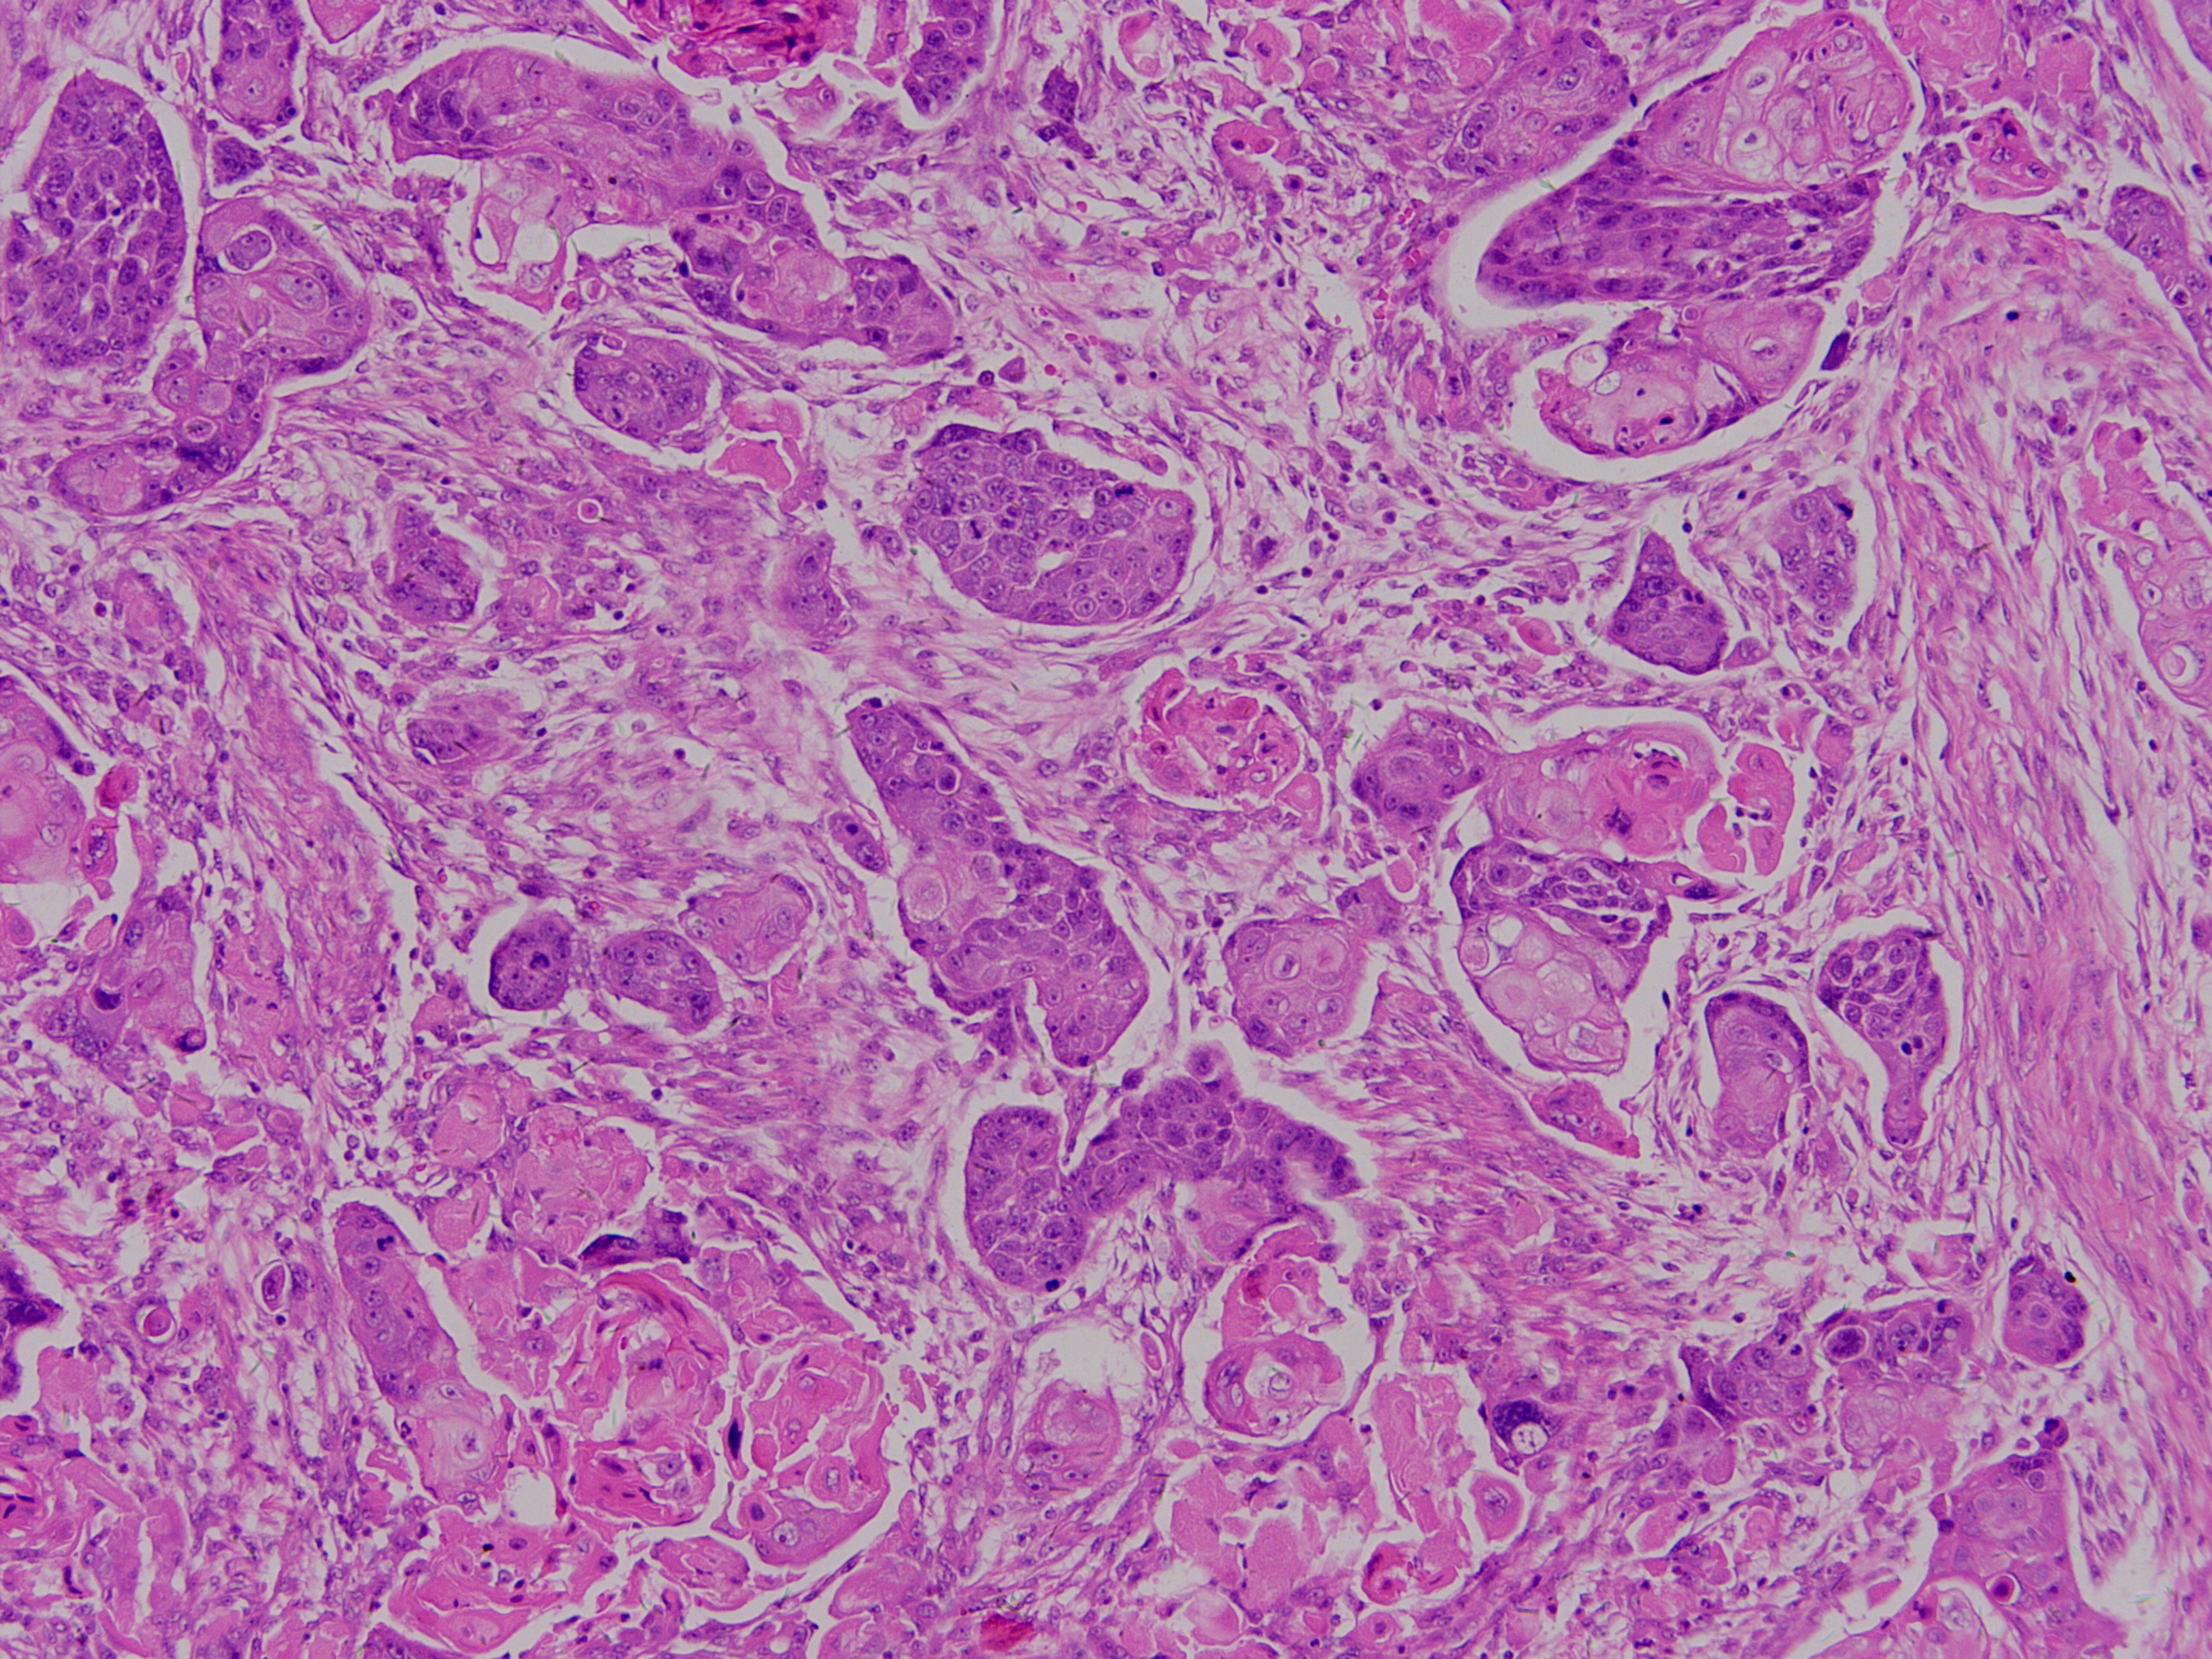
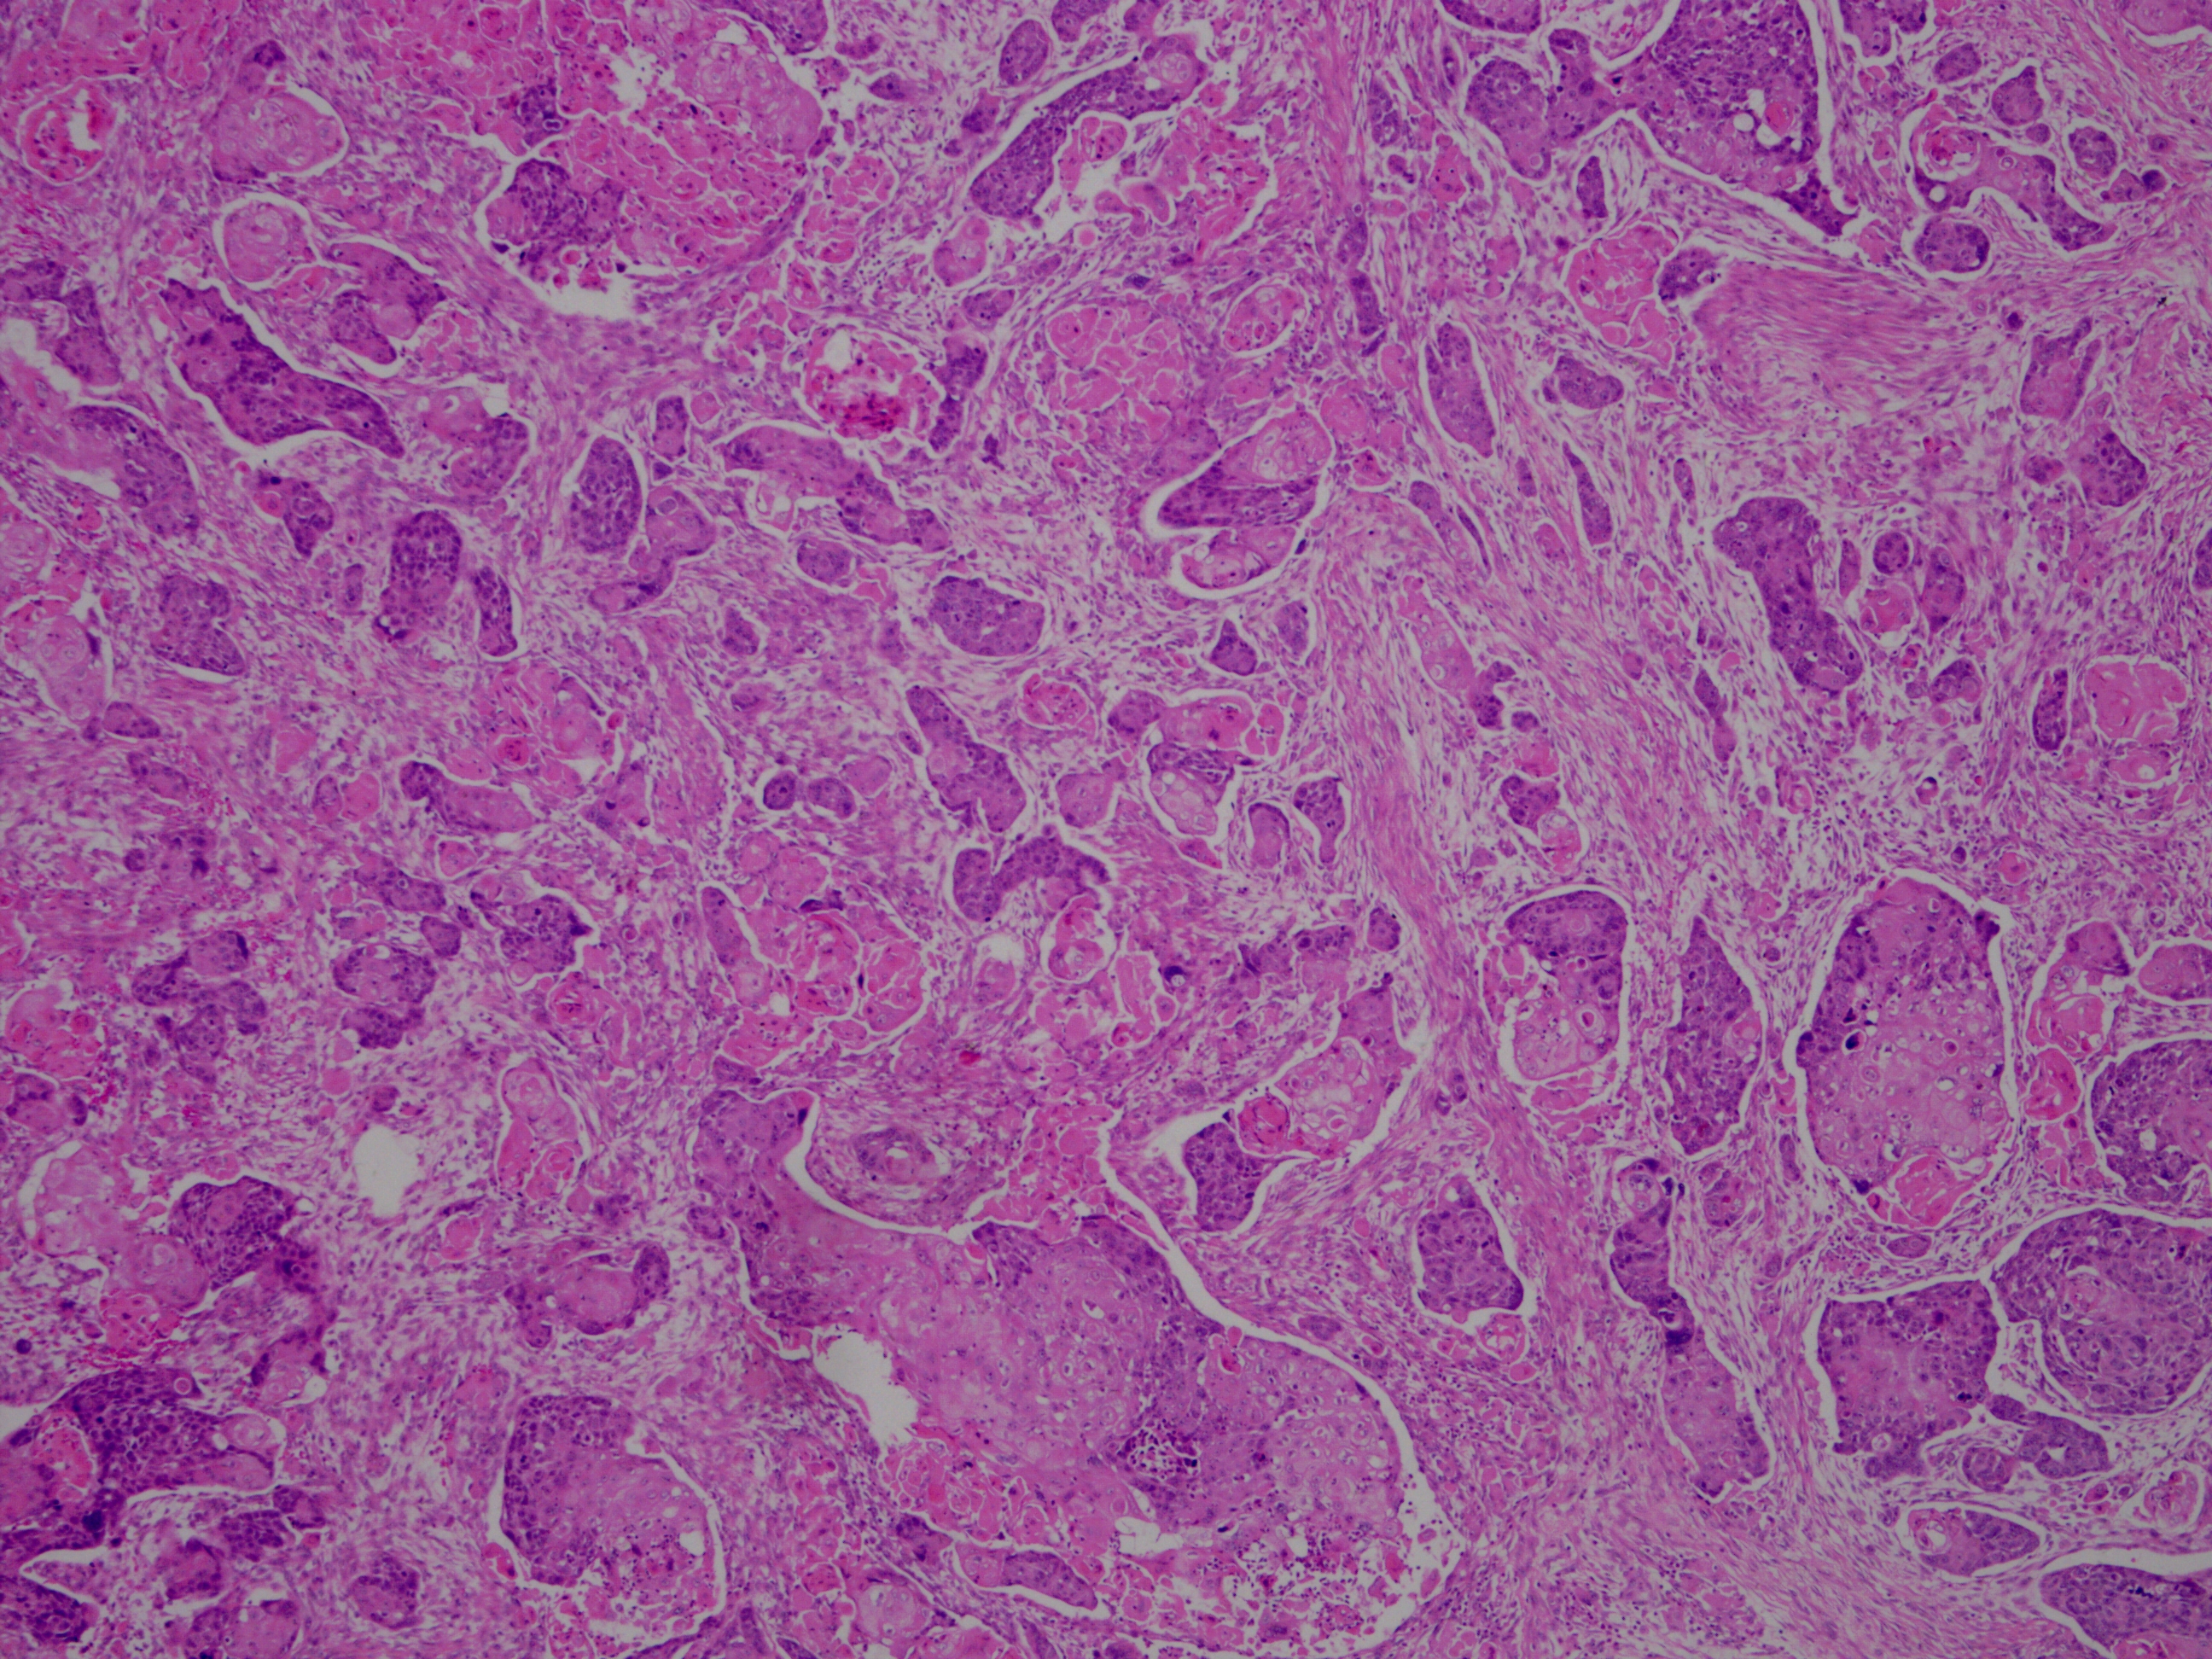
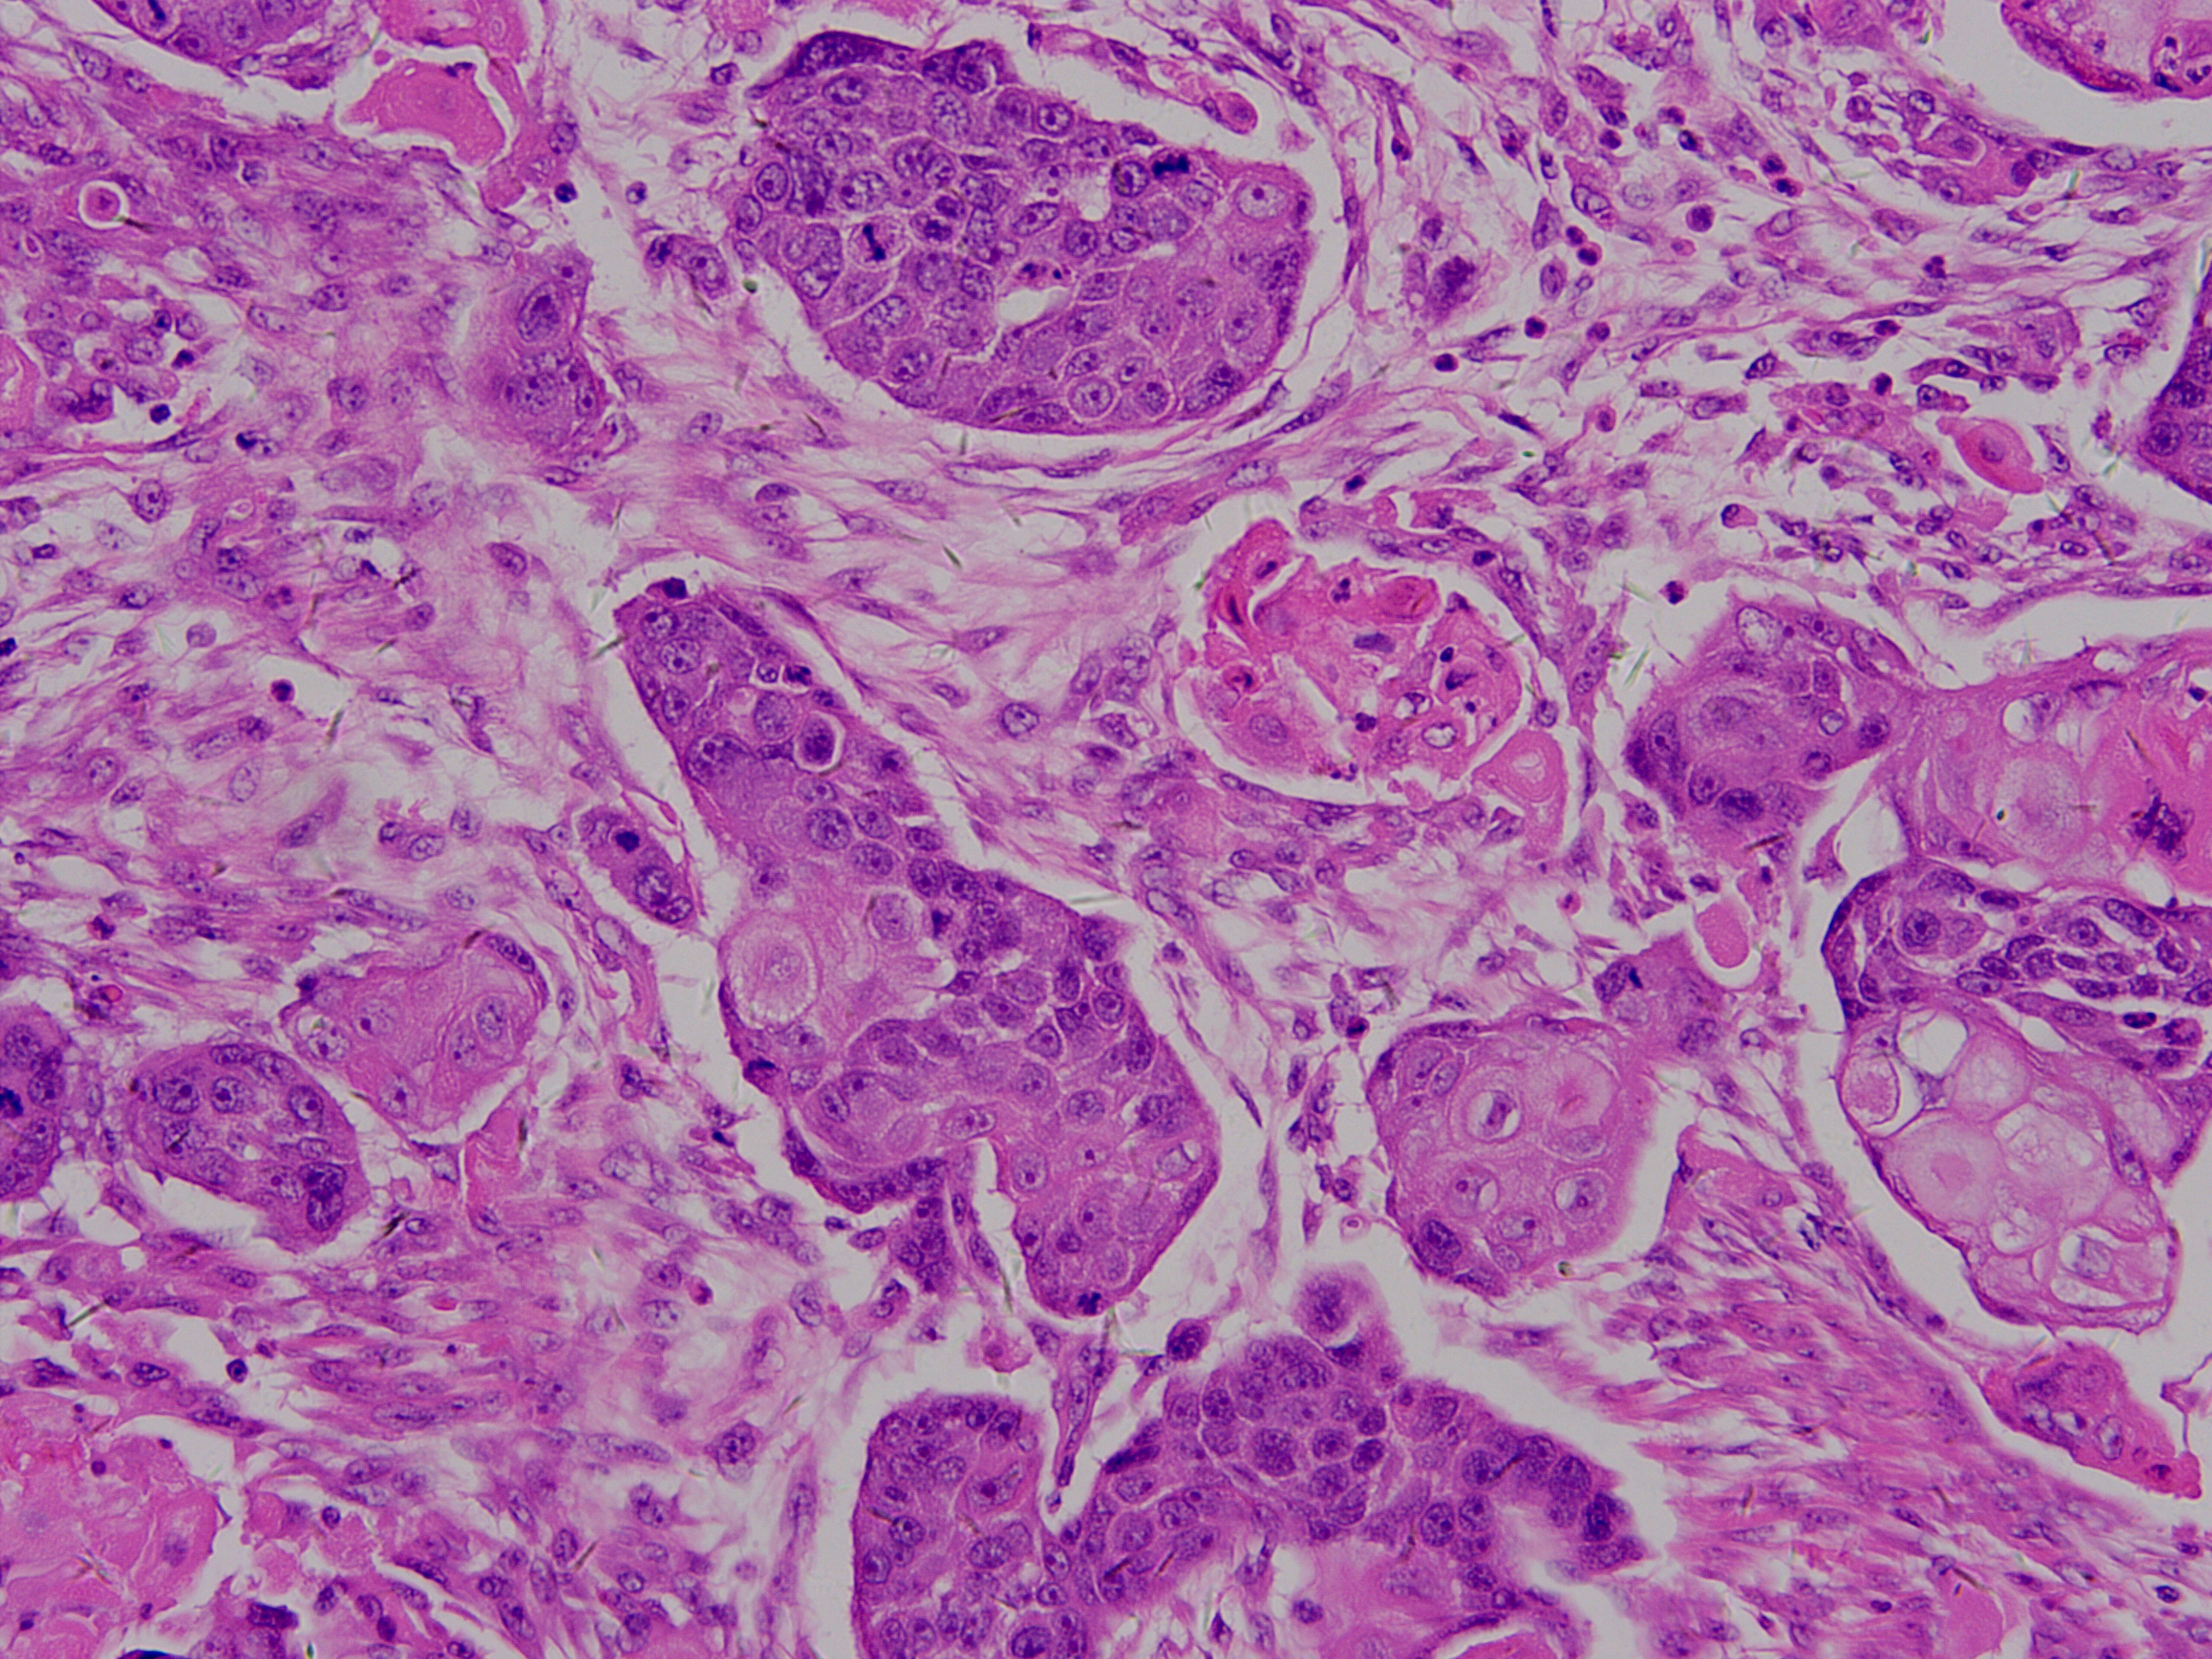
Hematoxylin and eosin section from the gingiva or jaw, with the tumor core photographed through the microscope at ×100, ×40 and ×200, in that order.
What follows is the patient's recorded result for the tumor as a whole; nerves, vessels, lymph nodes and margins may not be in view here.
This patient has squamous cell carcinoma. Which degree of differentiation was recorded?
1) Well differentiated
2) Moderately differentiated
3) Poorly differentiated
Moderately differentiated (option 2).
The record notes regional lymph node metastasis. The record shows no intravascular tumor emboli or perineural invasion. The surgical margin was negative.